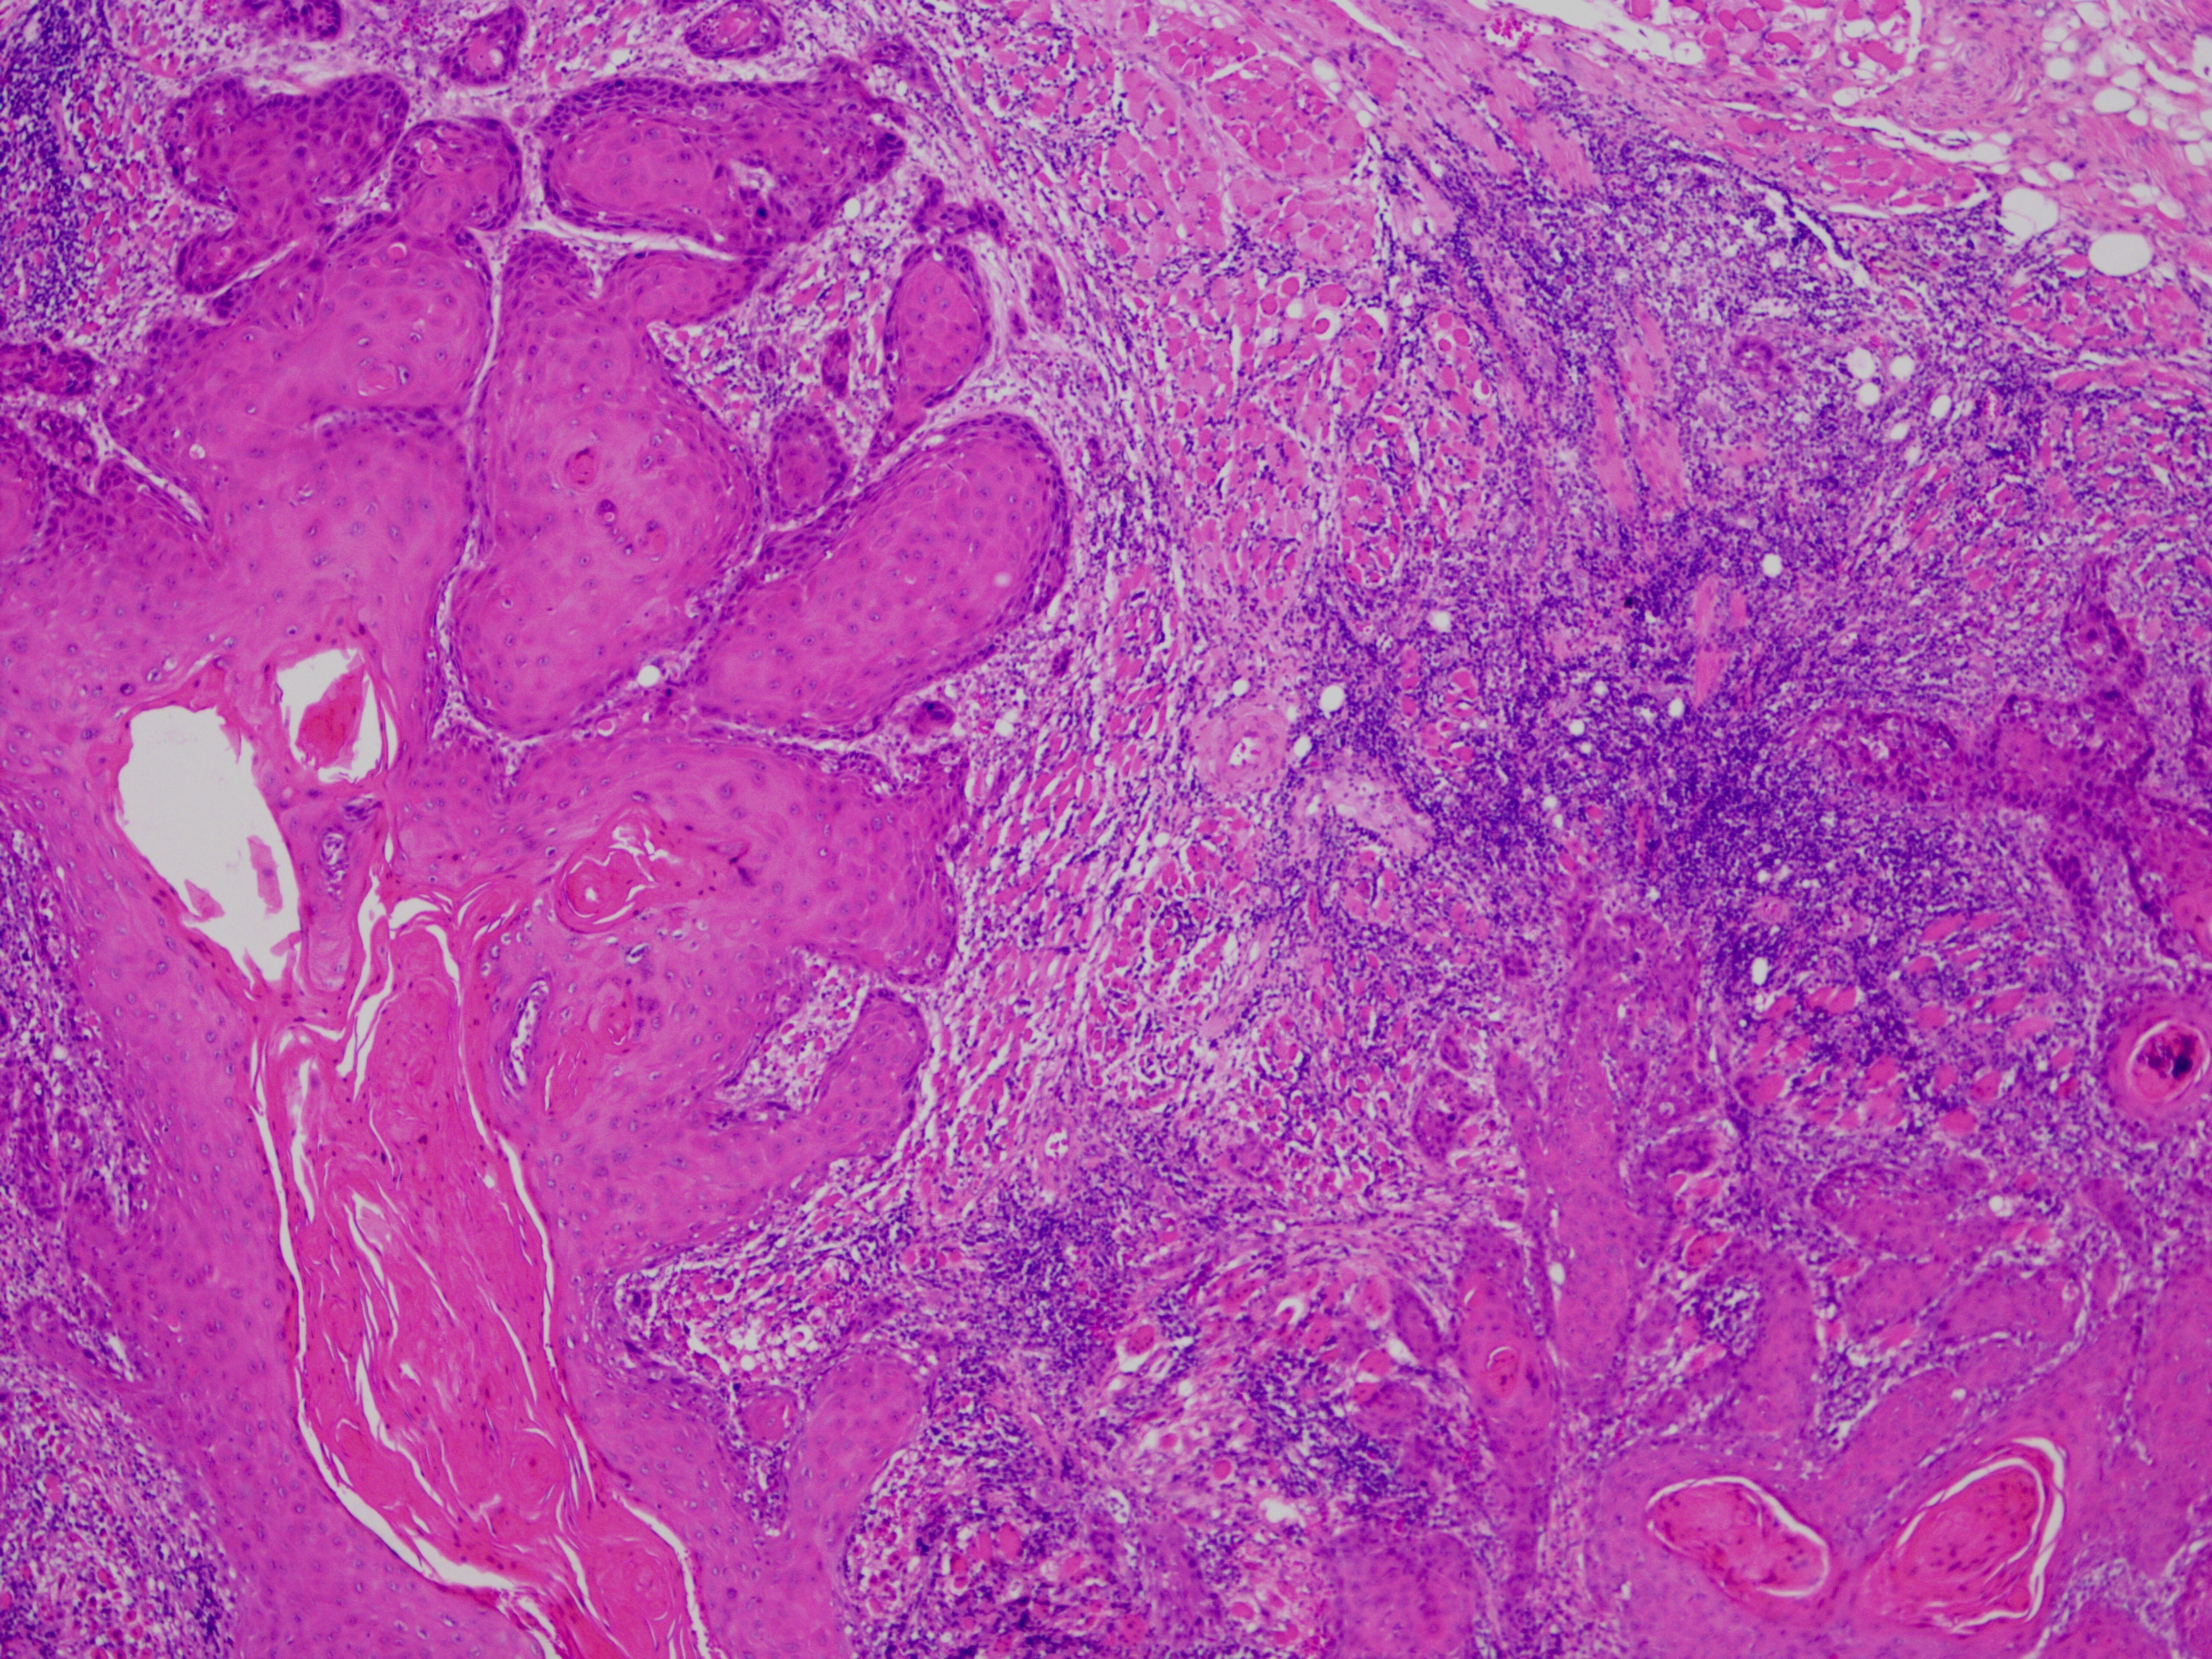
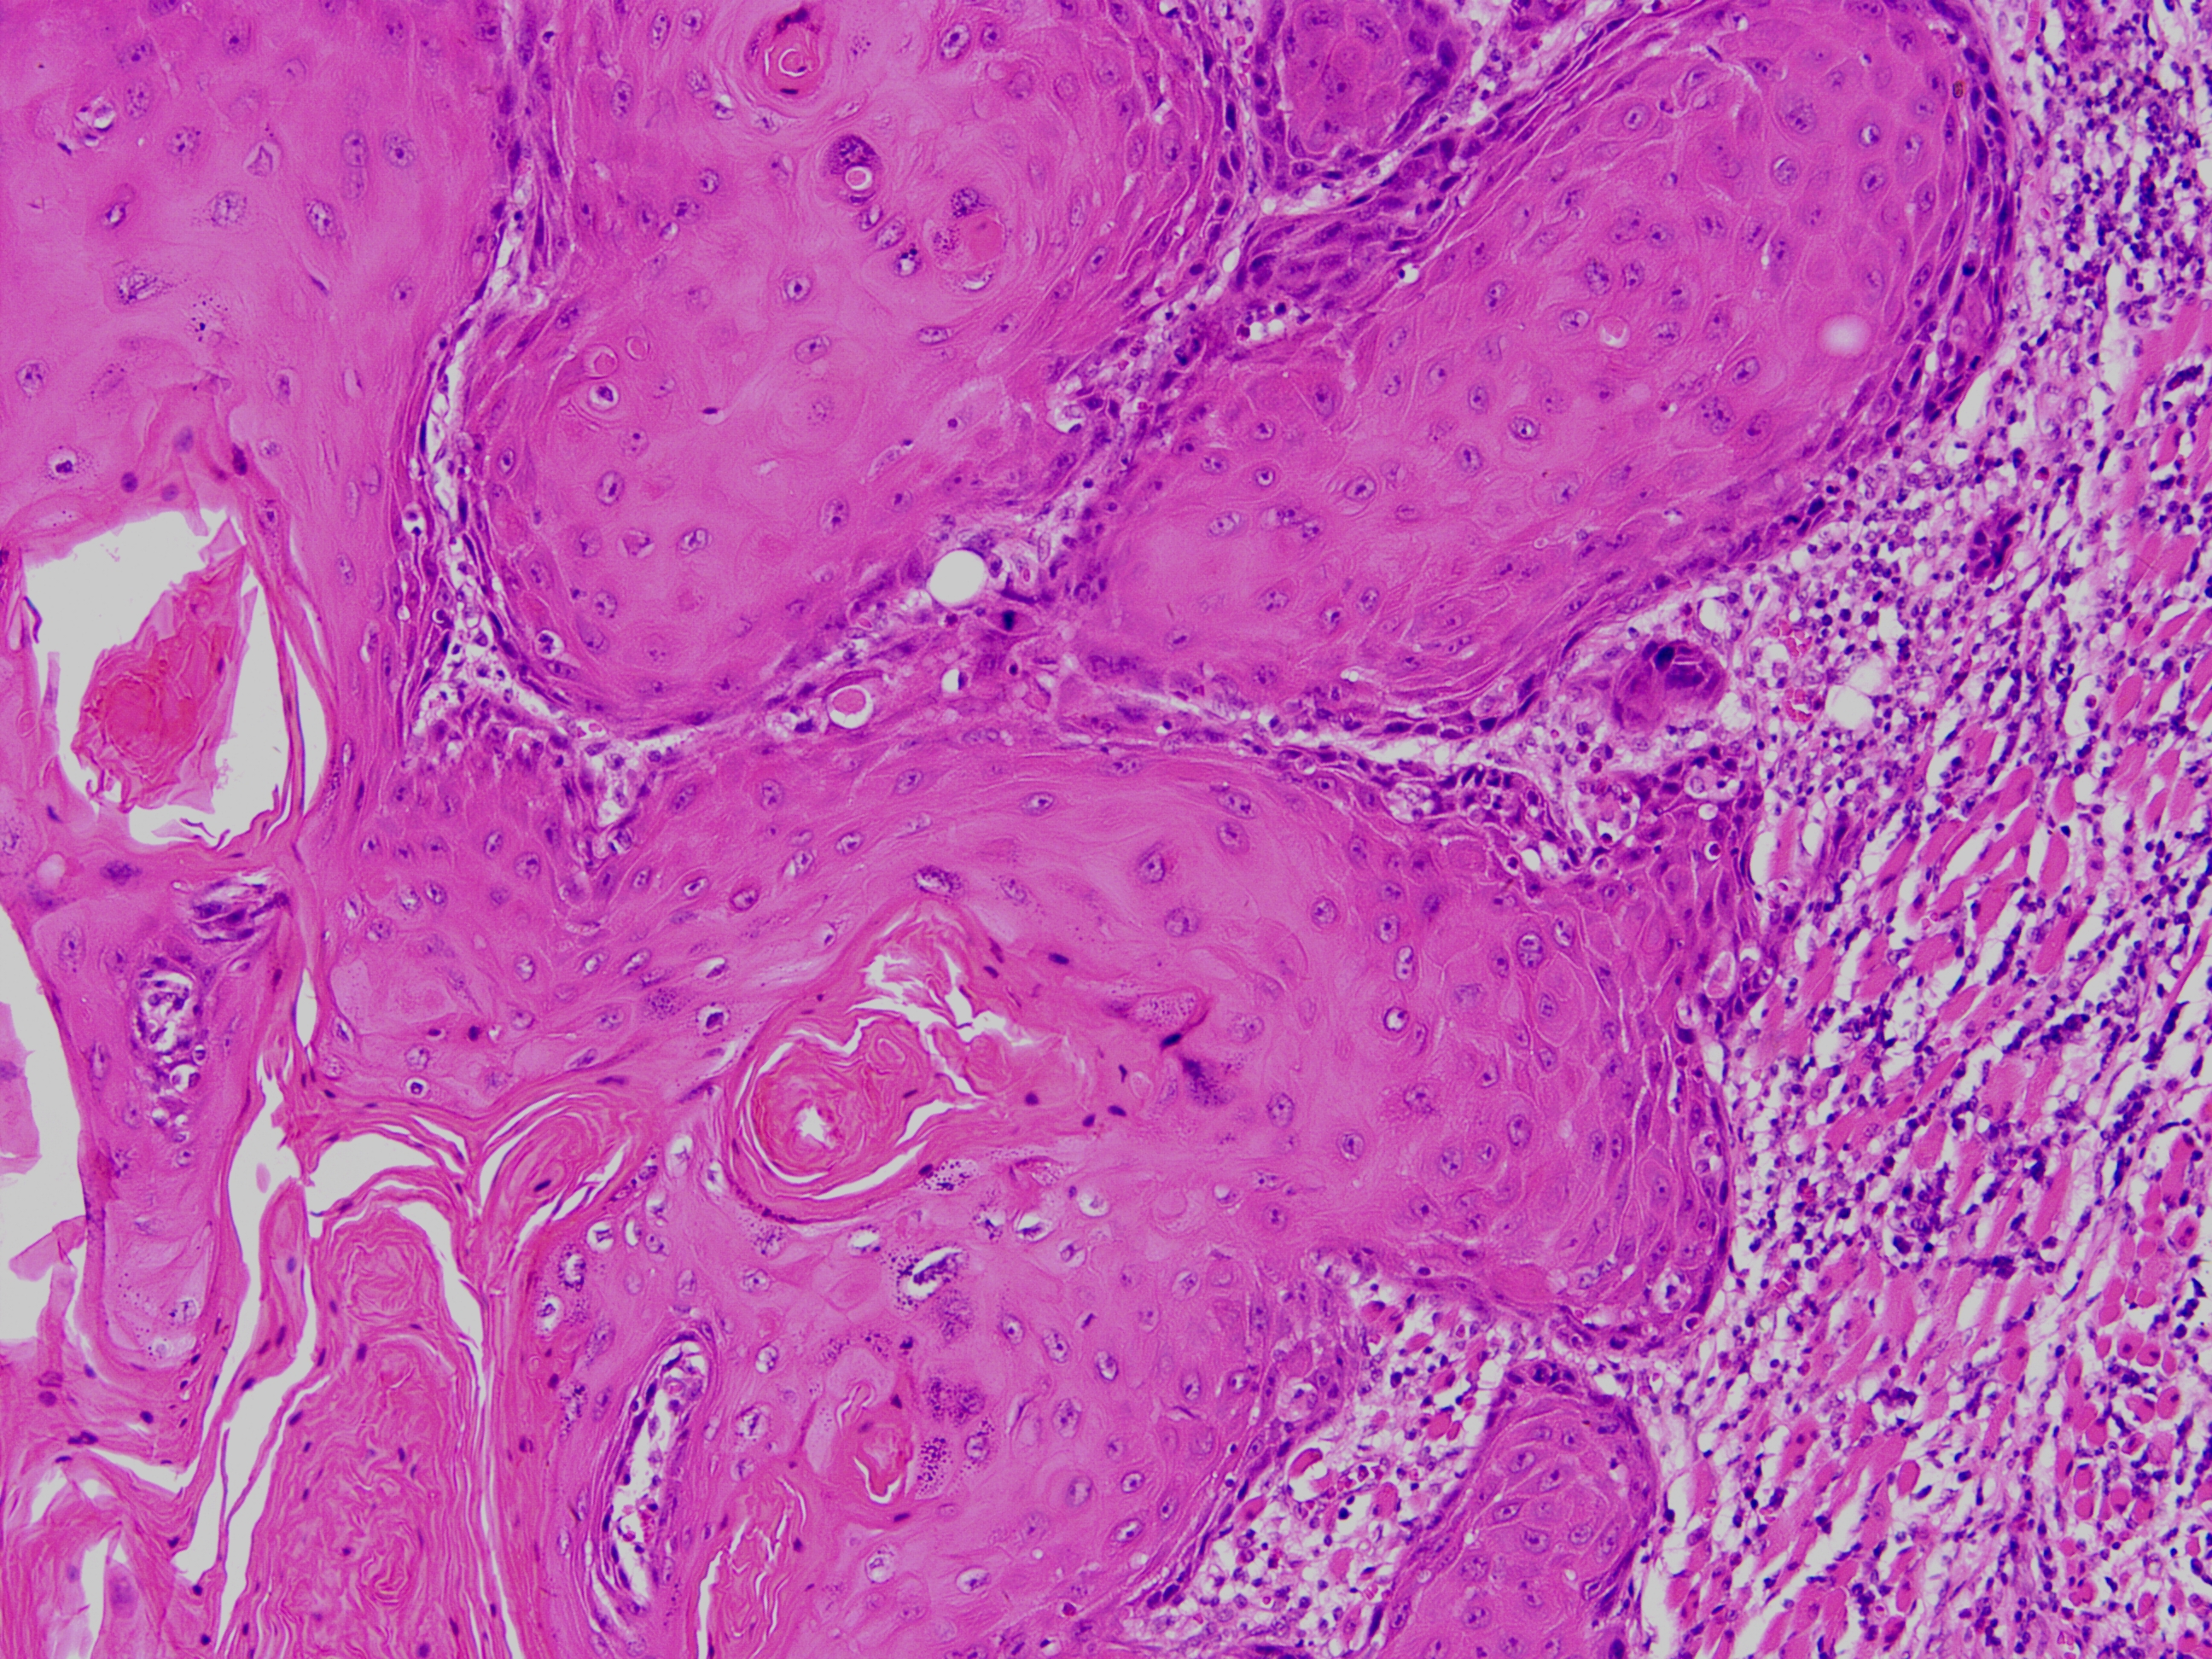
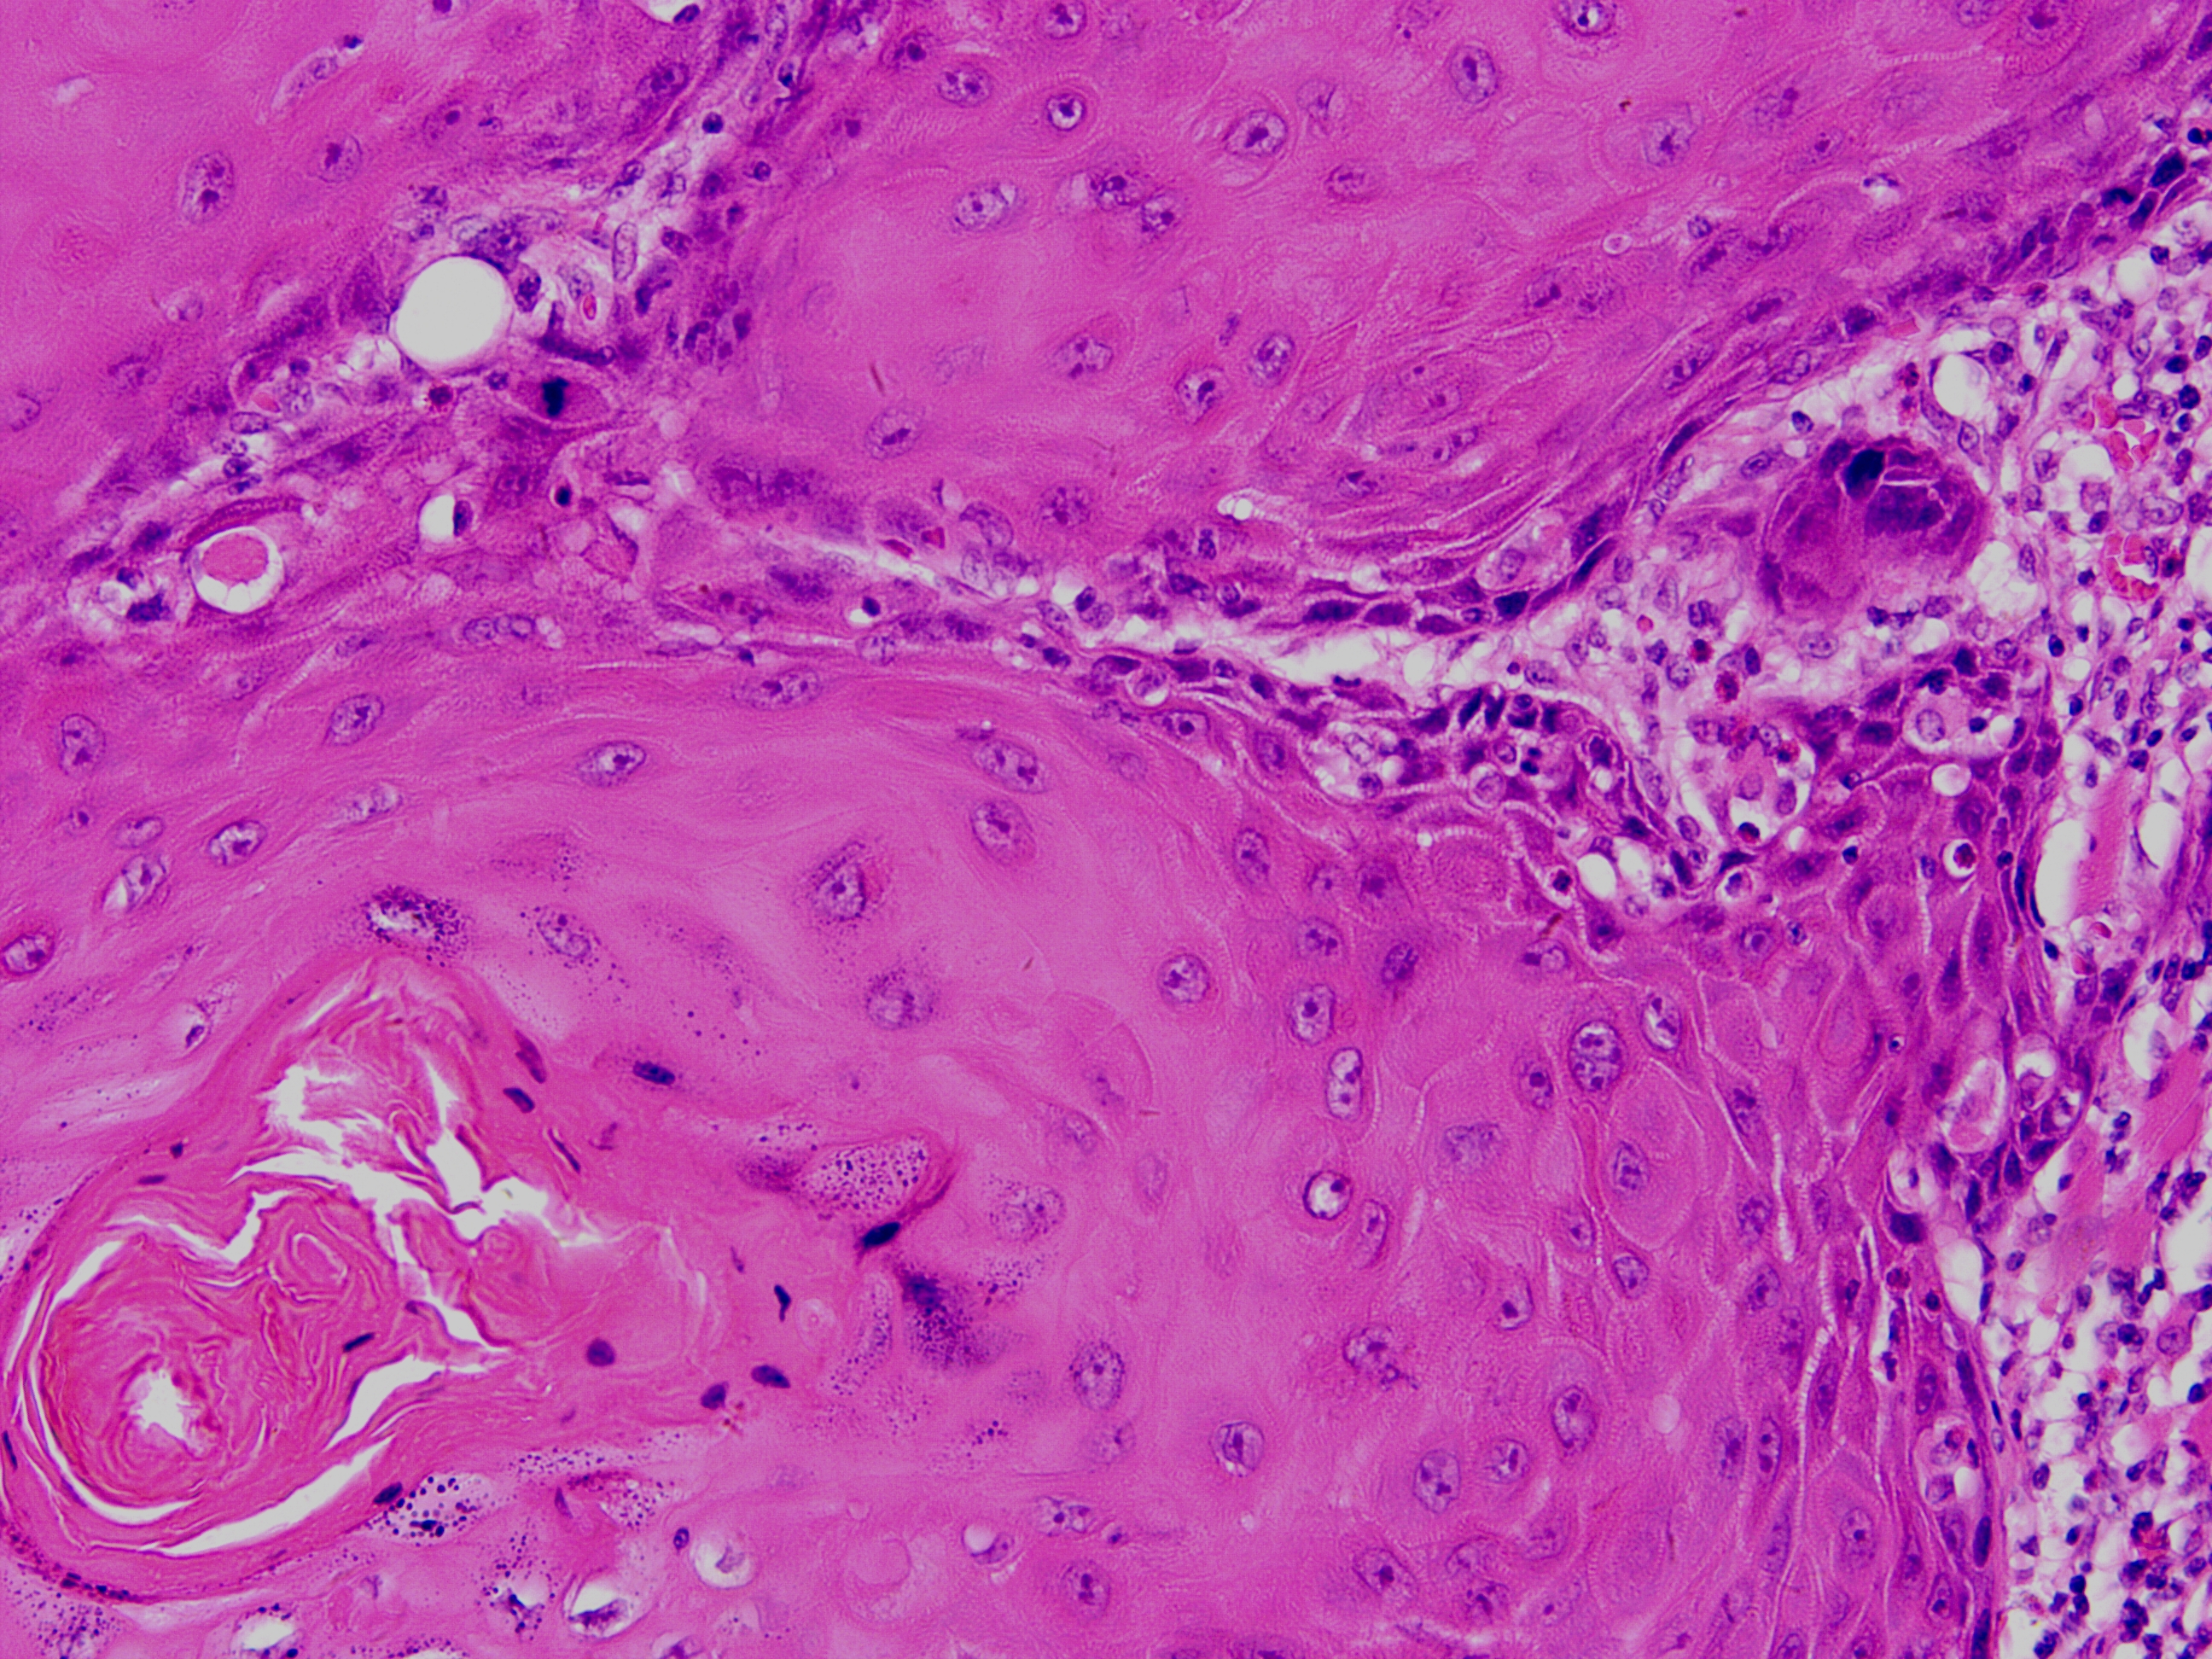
H&E-stained tissue from a patient who had surgery for a lesion of the tongue. The photos show the lesion at ×40, ×100 and ×200, in that order.
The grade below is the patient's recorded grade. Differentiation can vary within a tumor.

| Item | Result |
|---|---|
| Diagnosis | squamous cell carcinoma |
| Tumor differentiation | moderately differentiated |